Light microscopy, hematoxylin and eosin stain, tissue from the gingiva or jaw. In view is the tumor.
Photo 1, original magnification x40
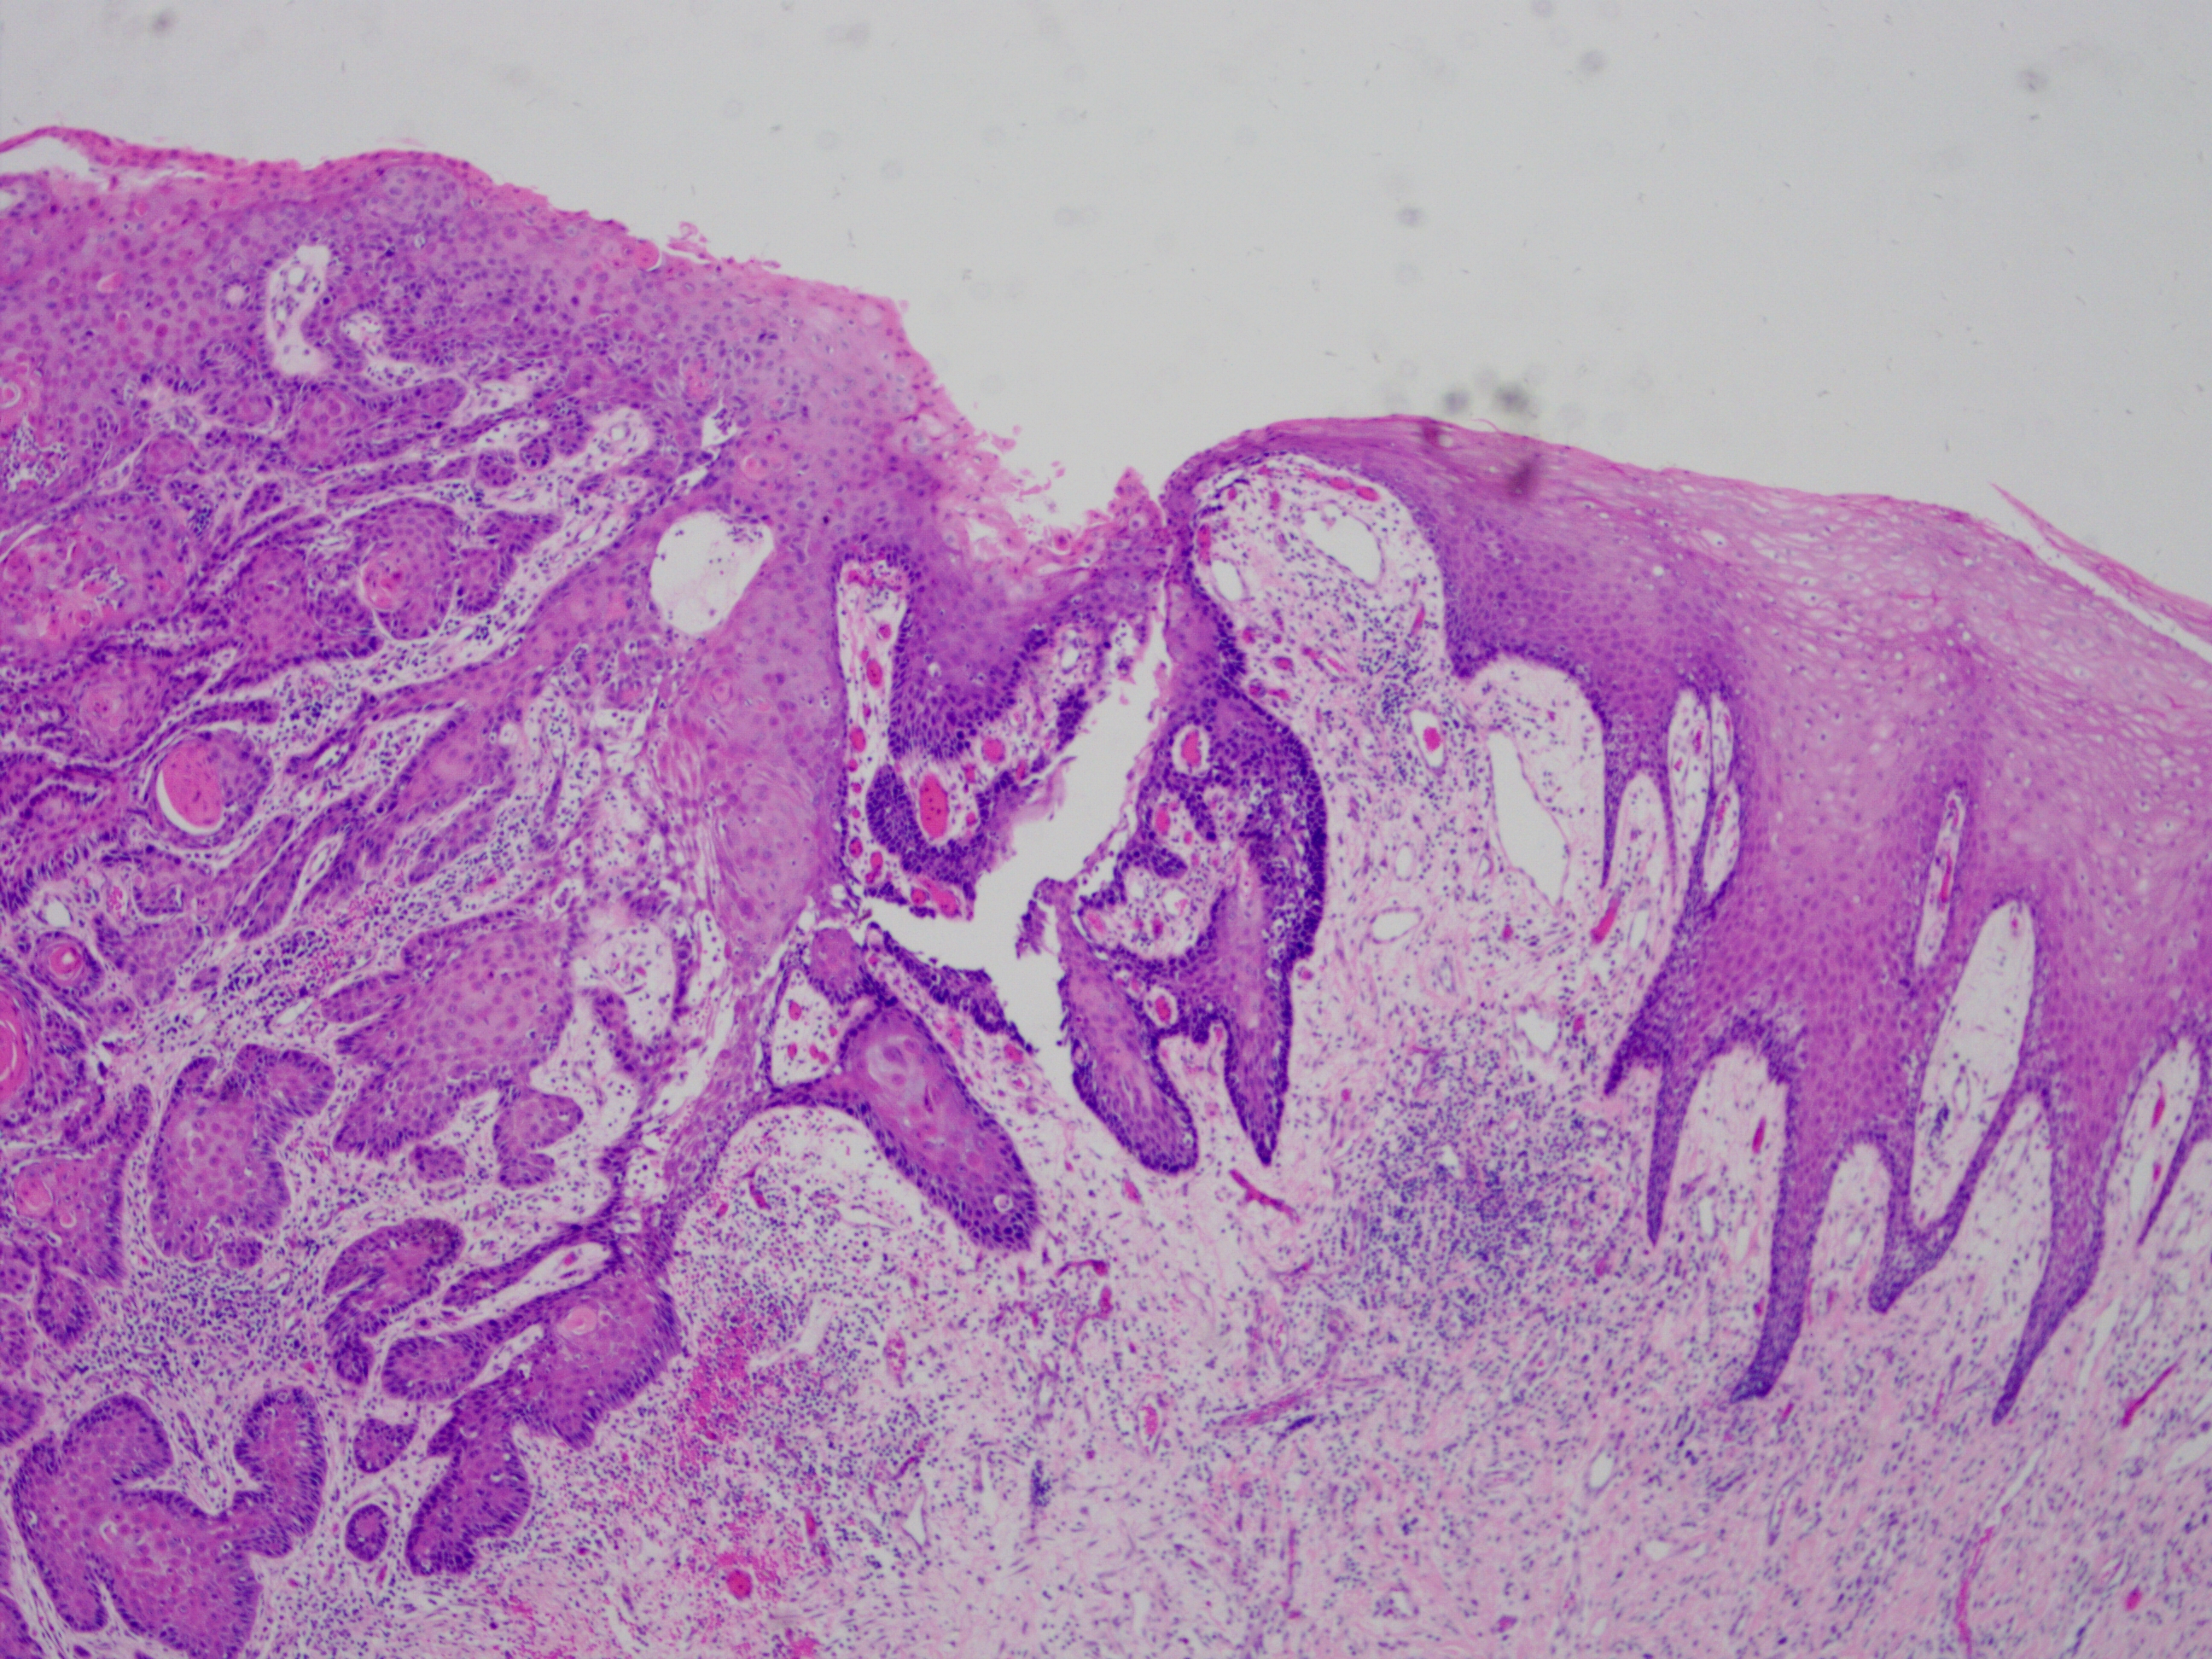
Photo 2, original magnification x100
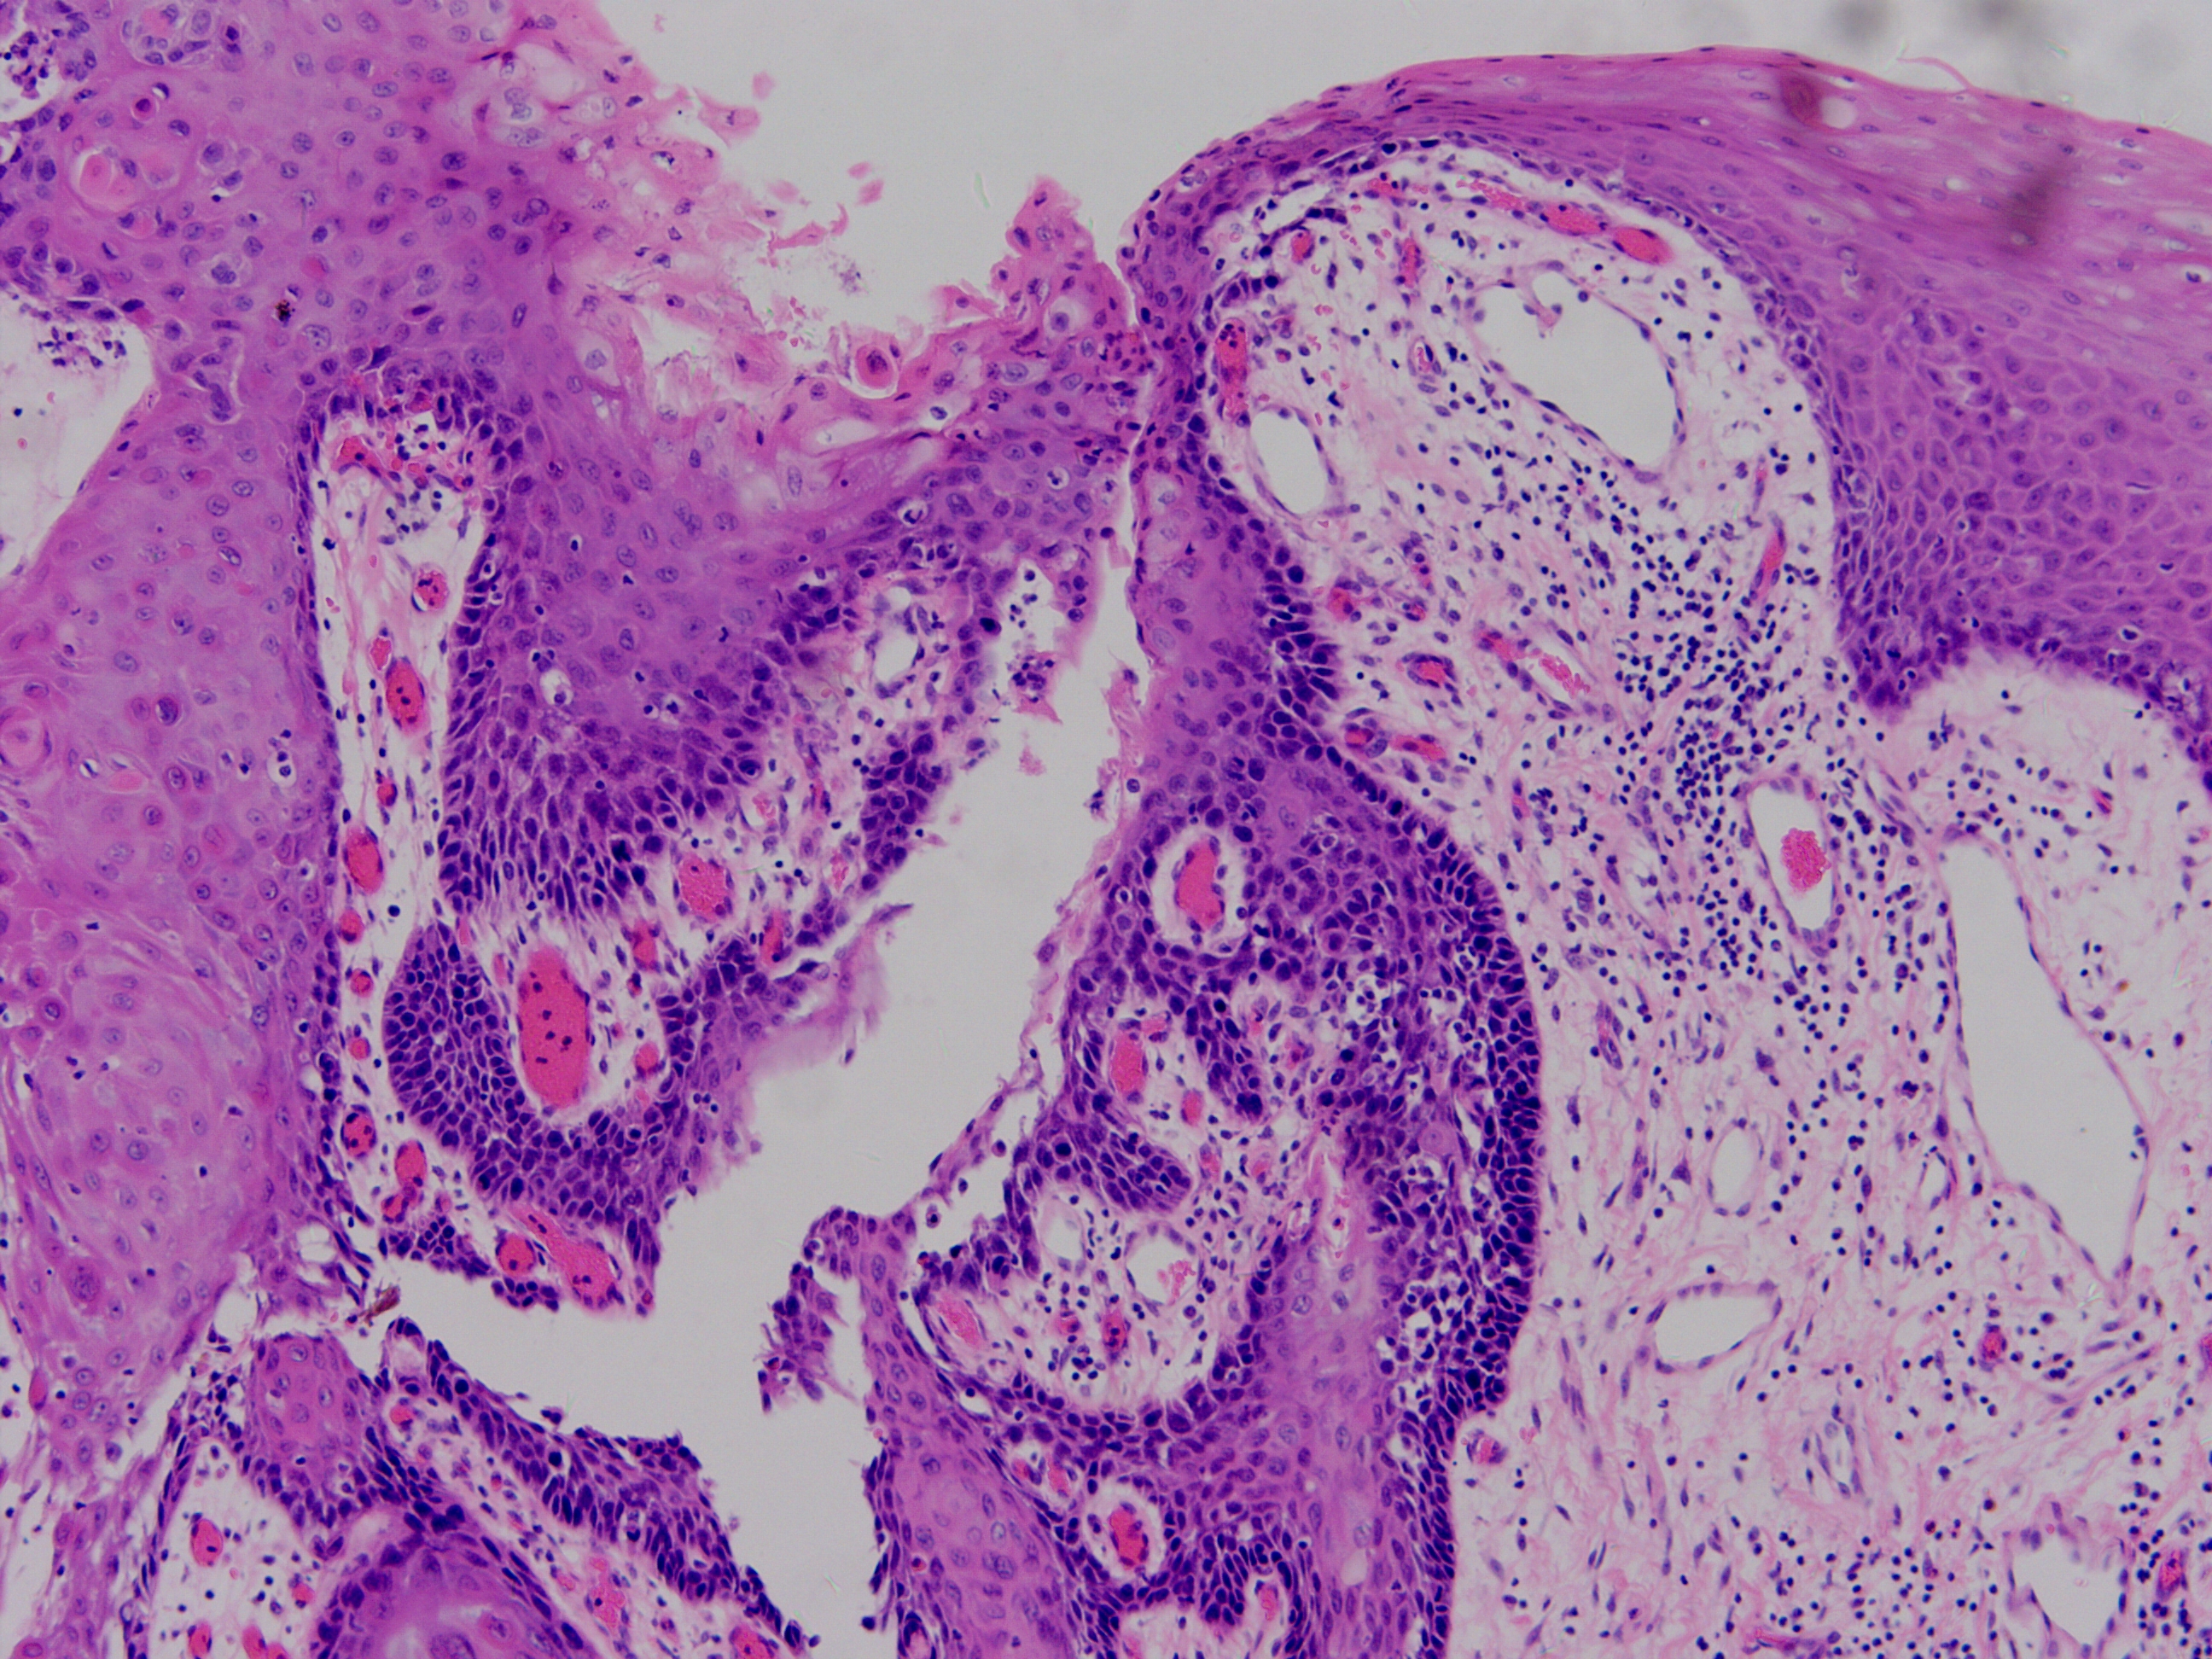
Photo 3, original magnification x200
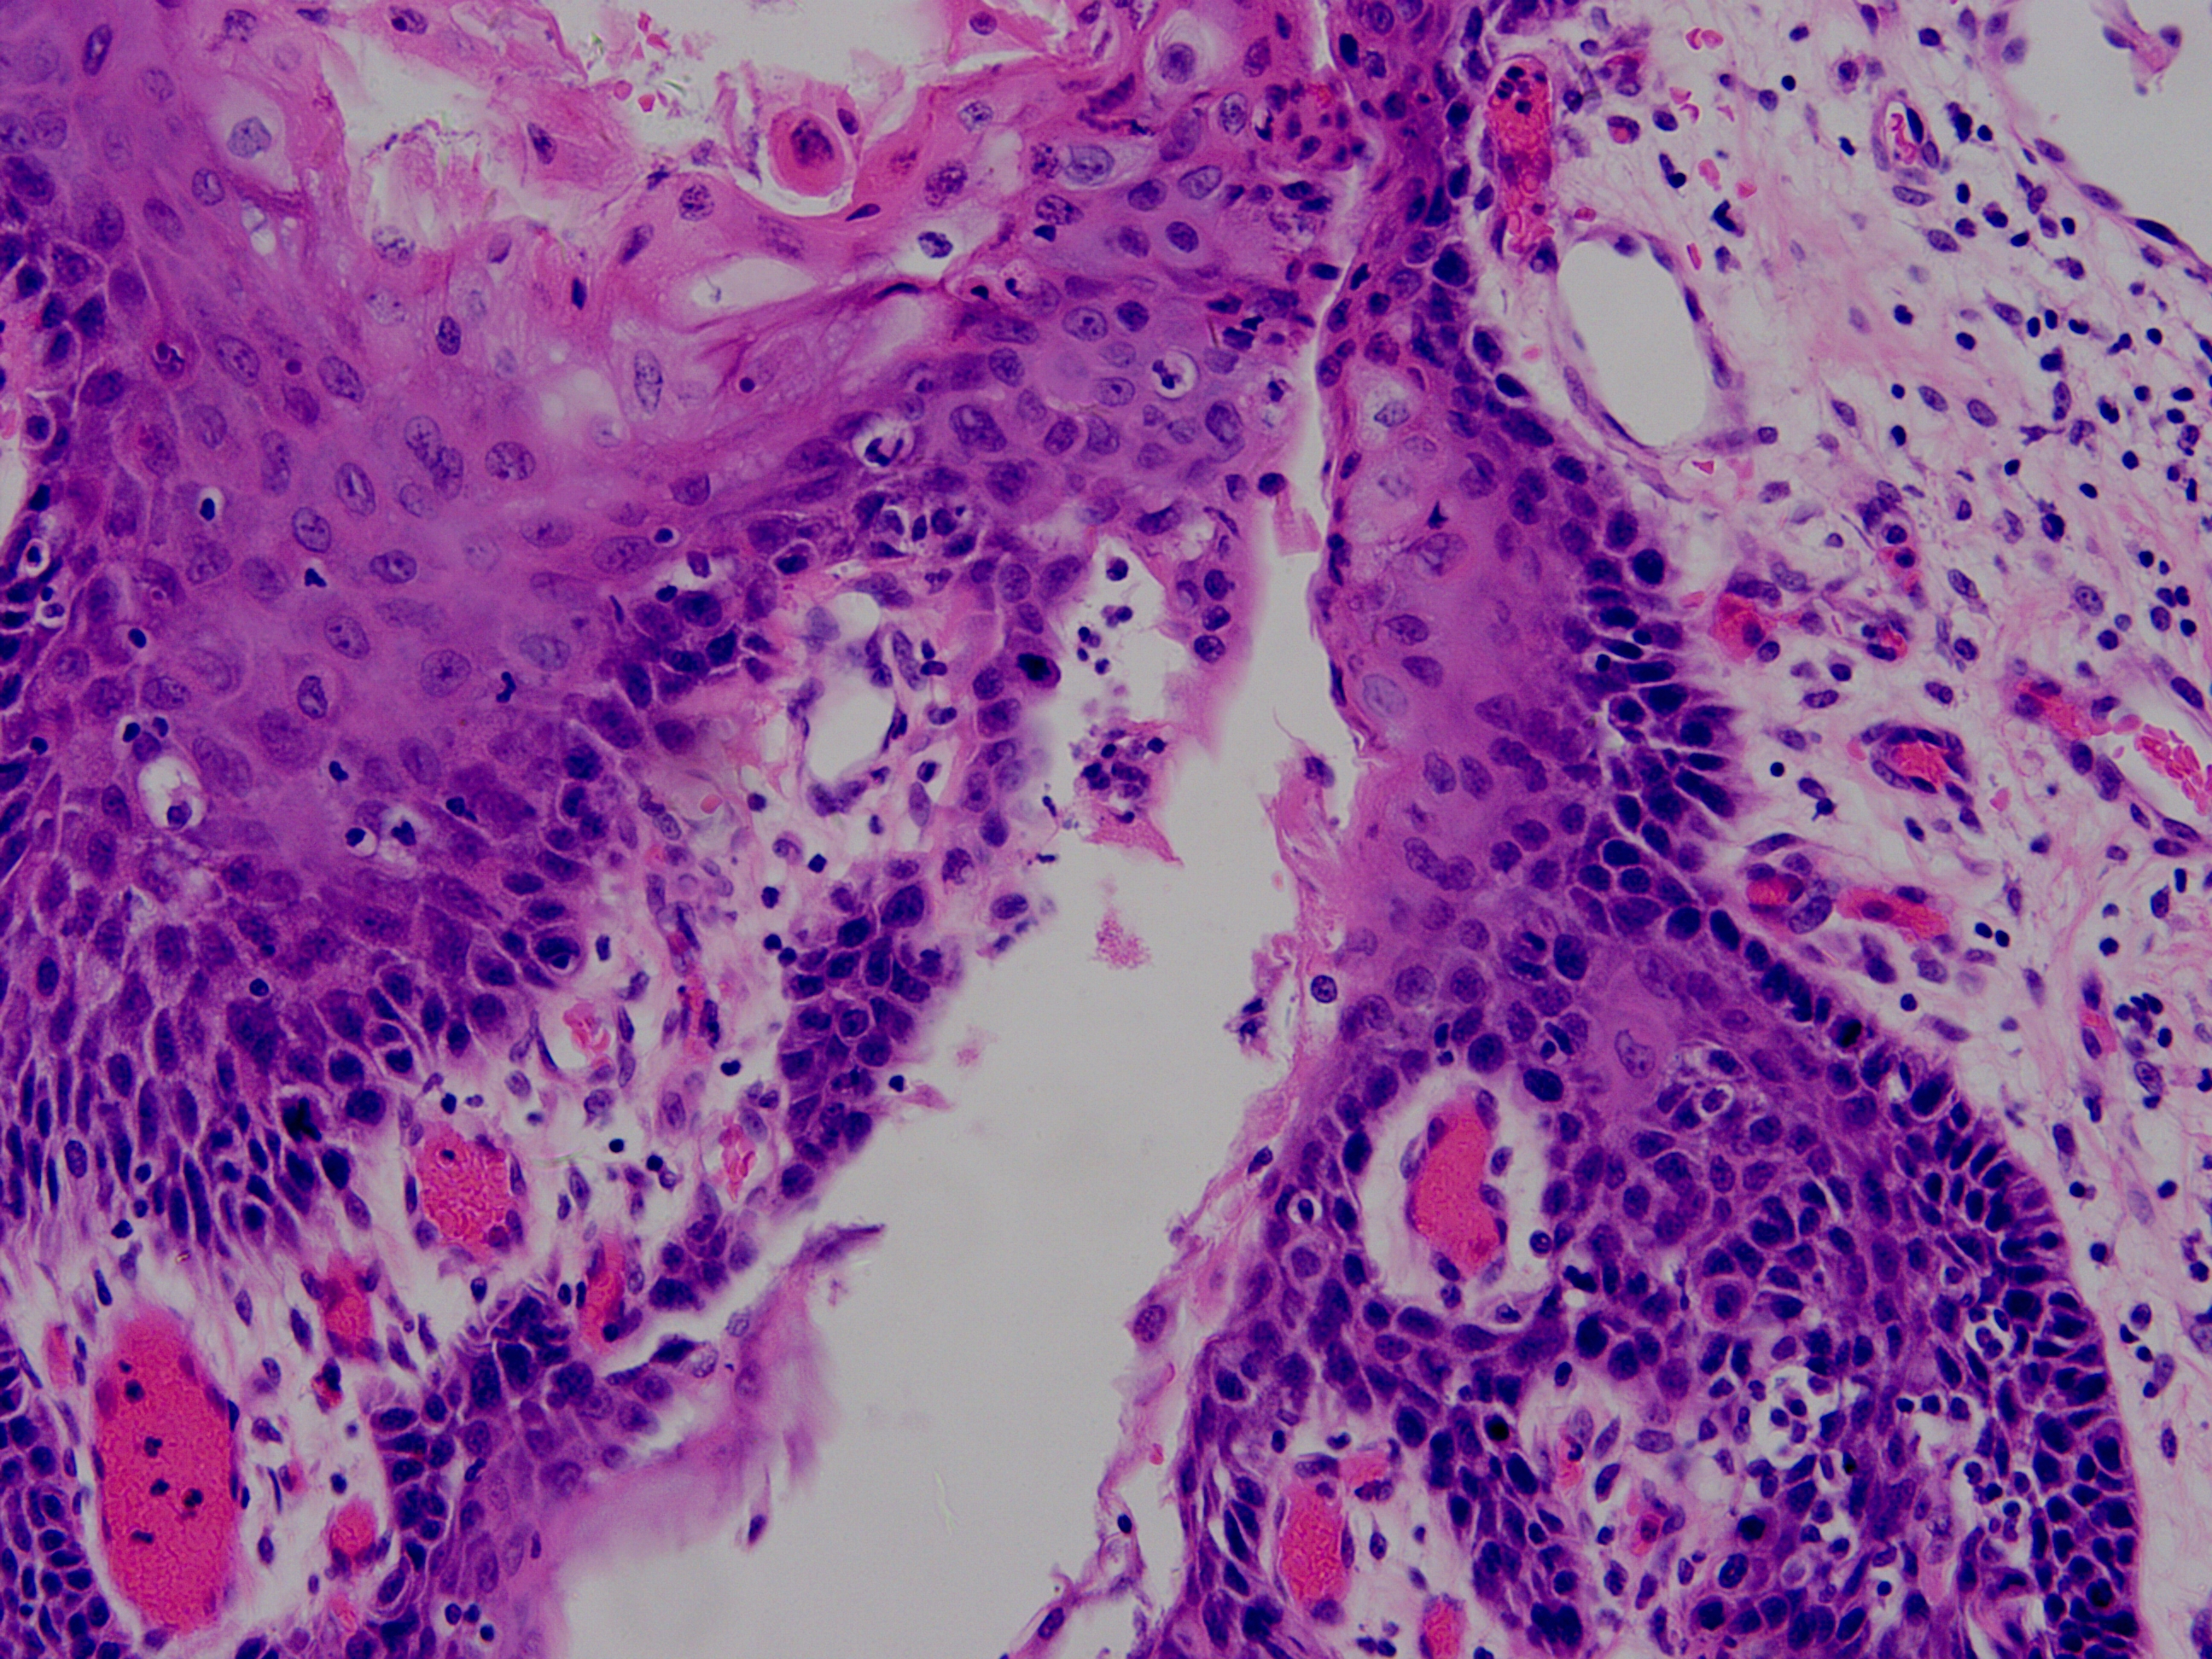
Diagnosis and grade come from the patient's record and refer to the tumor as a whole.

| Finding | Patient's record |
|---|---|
| Diagnosis | oral squamous cell carcinoma |
| Histologic grade | well differentiated |